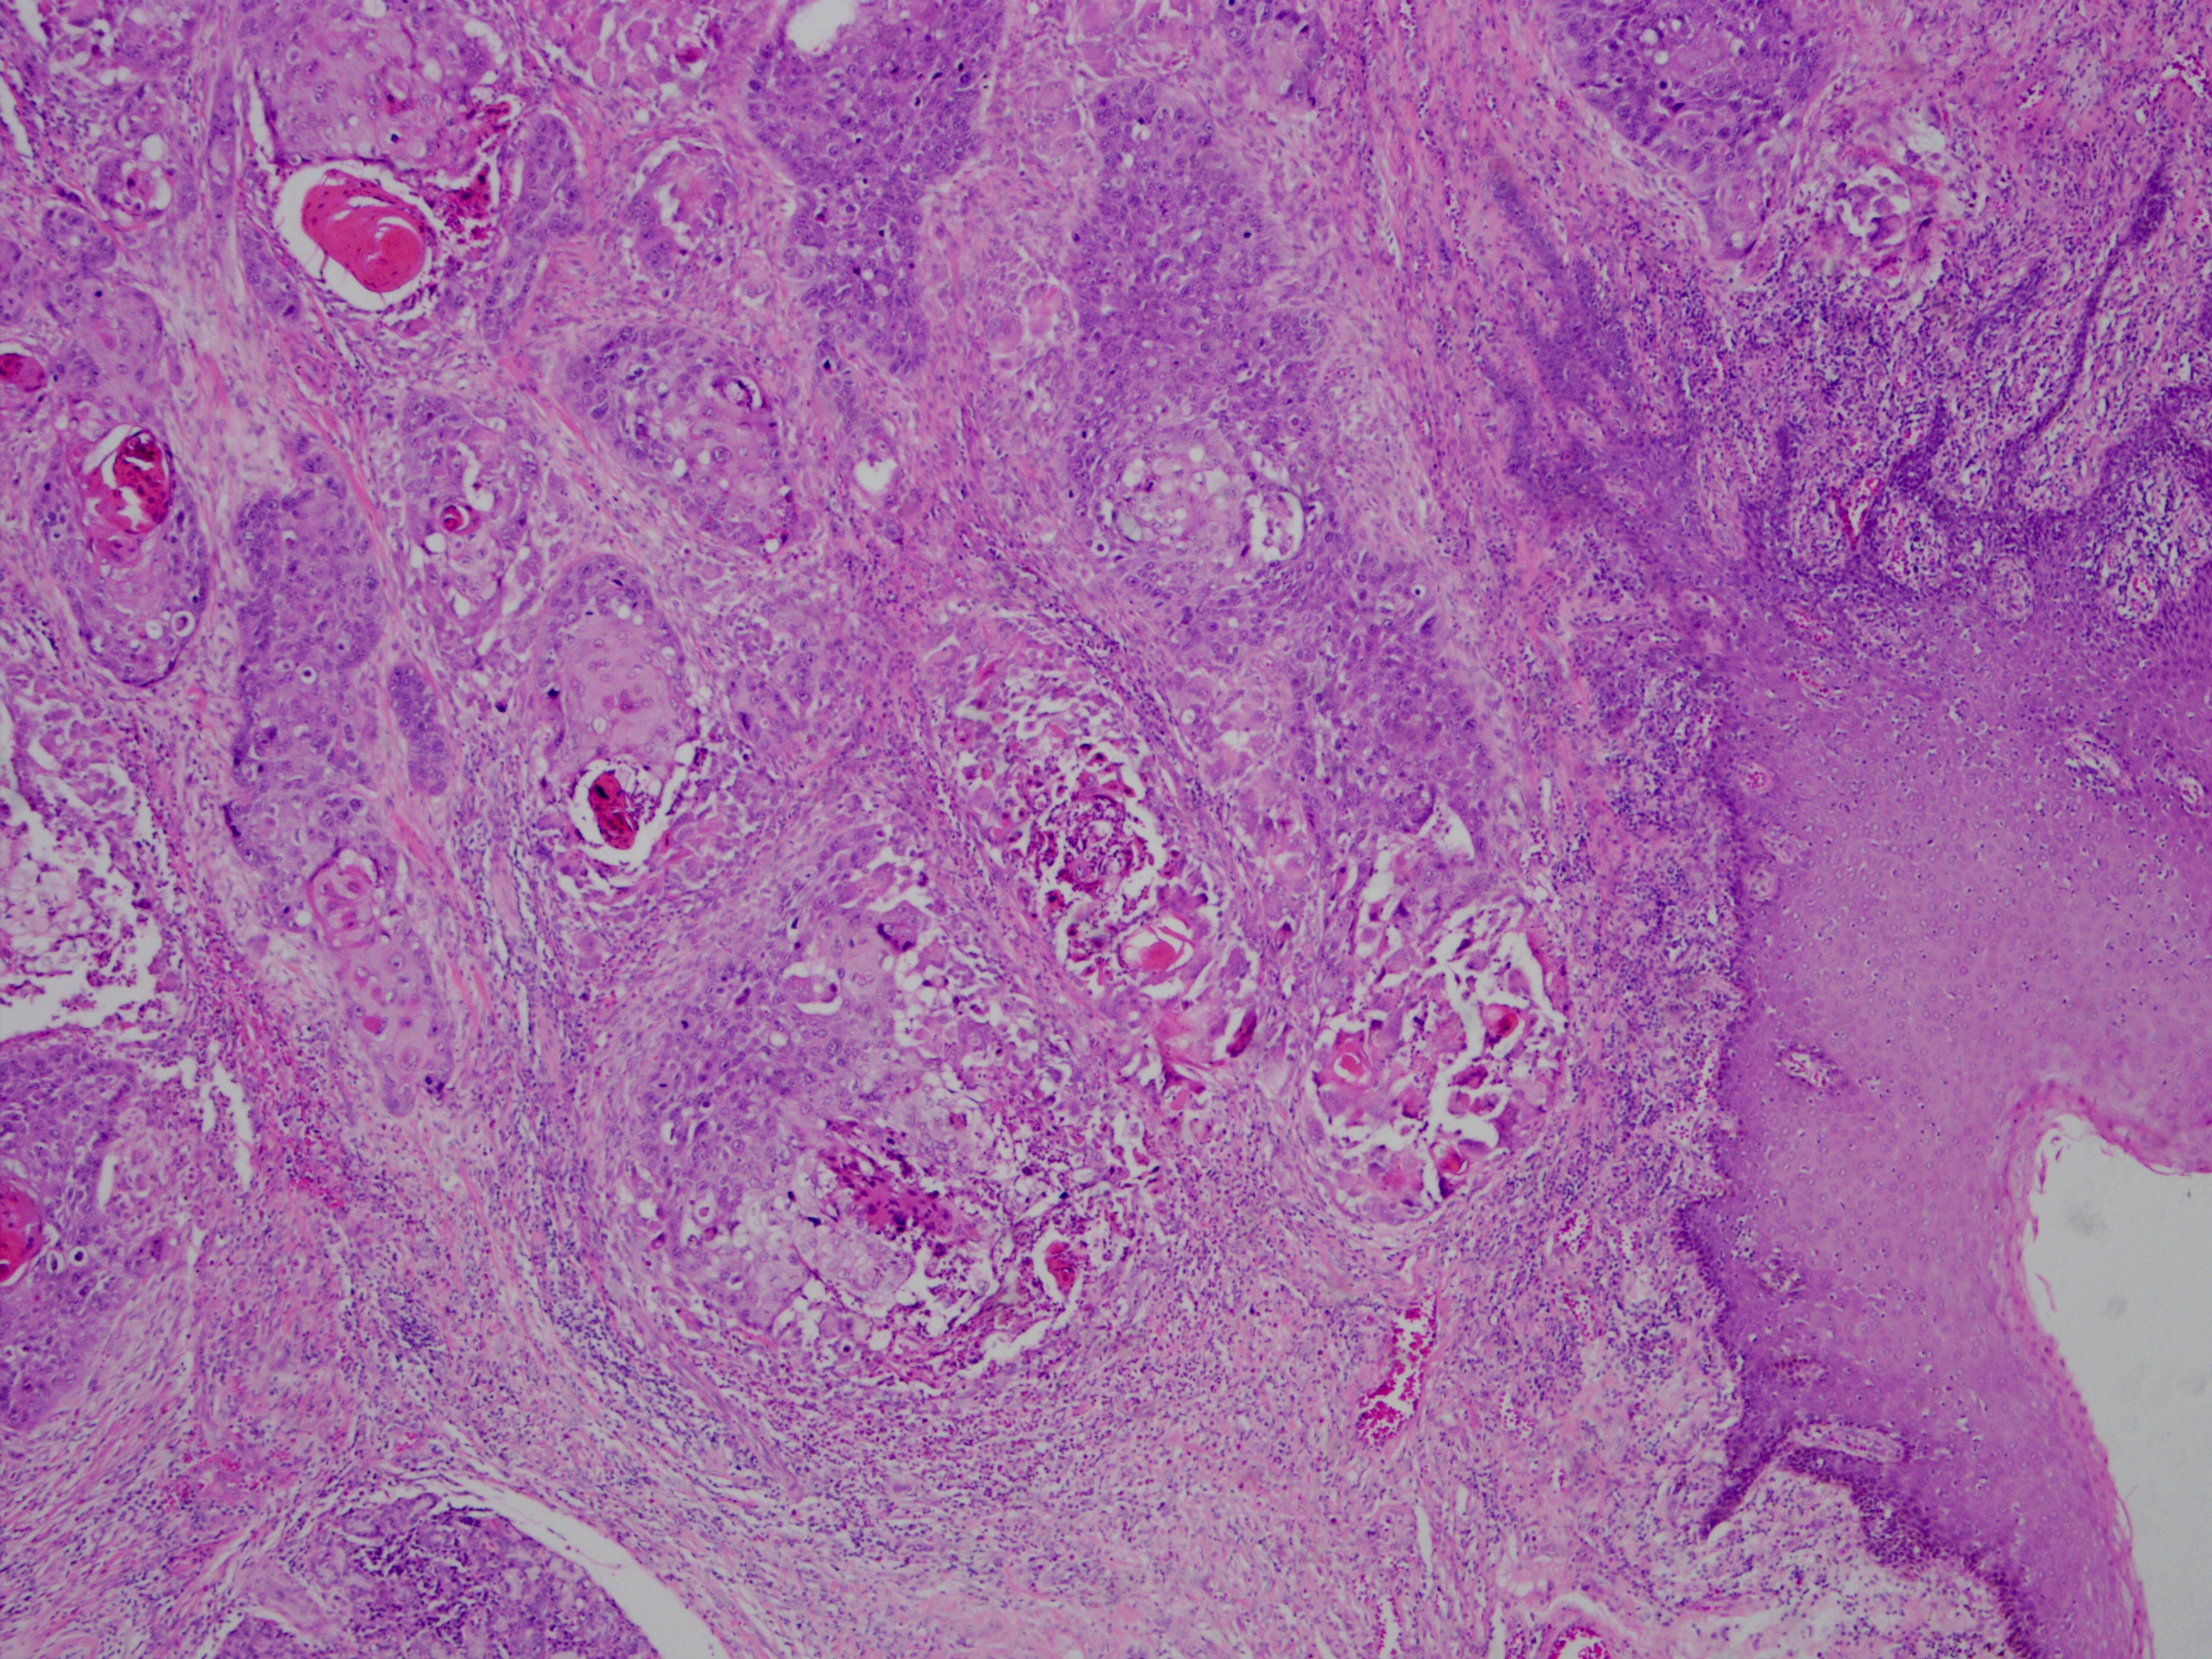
Image 1: H&E stain, 4x objective.
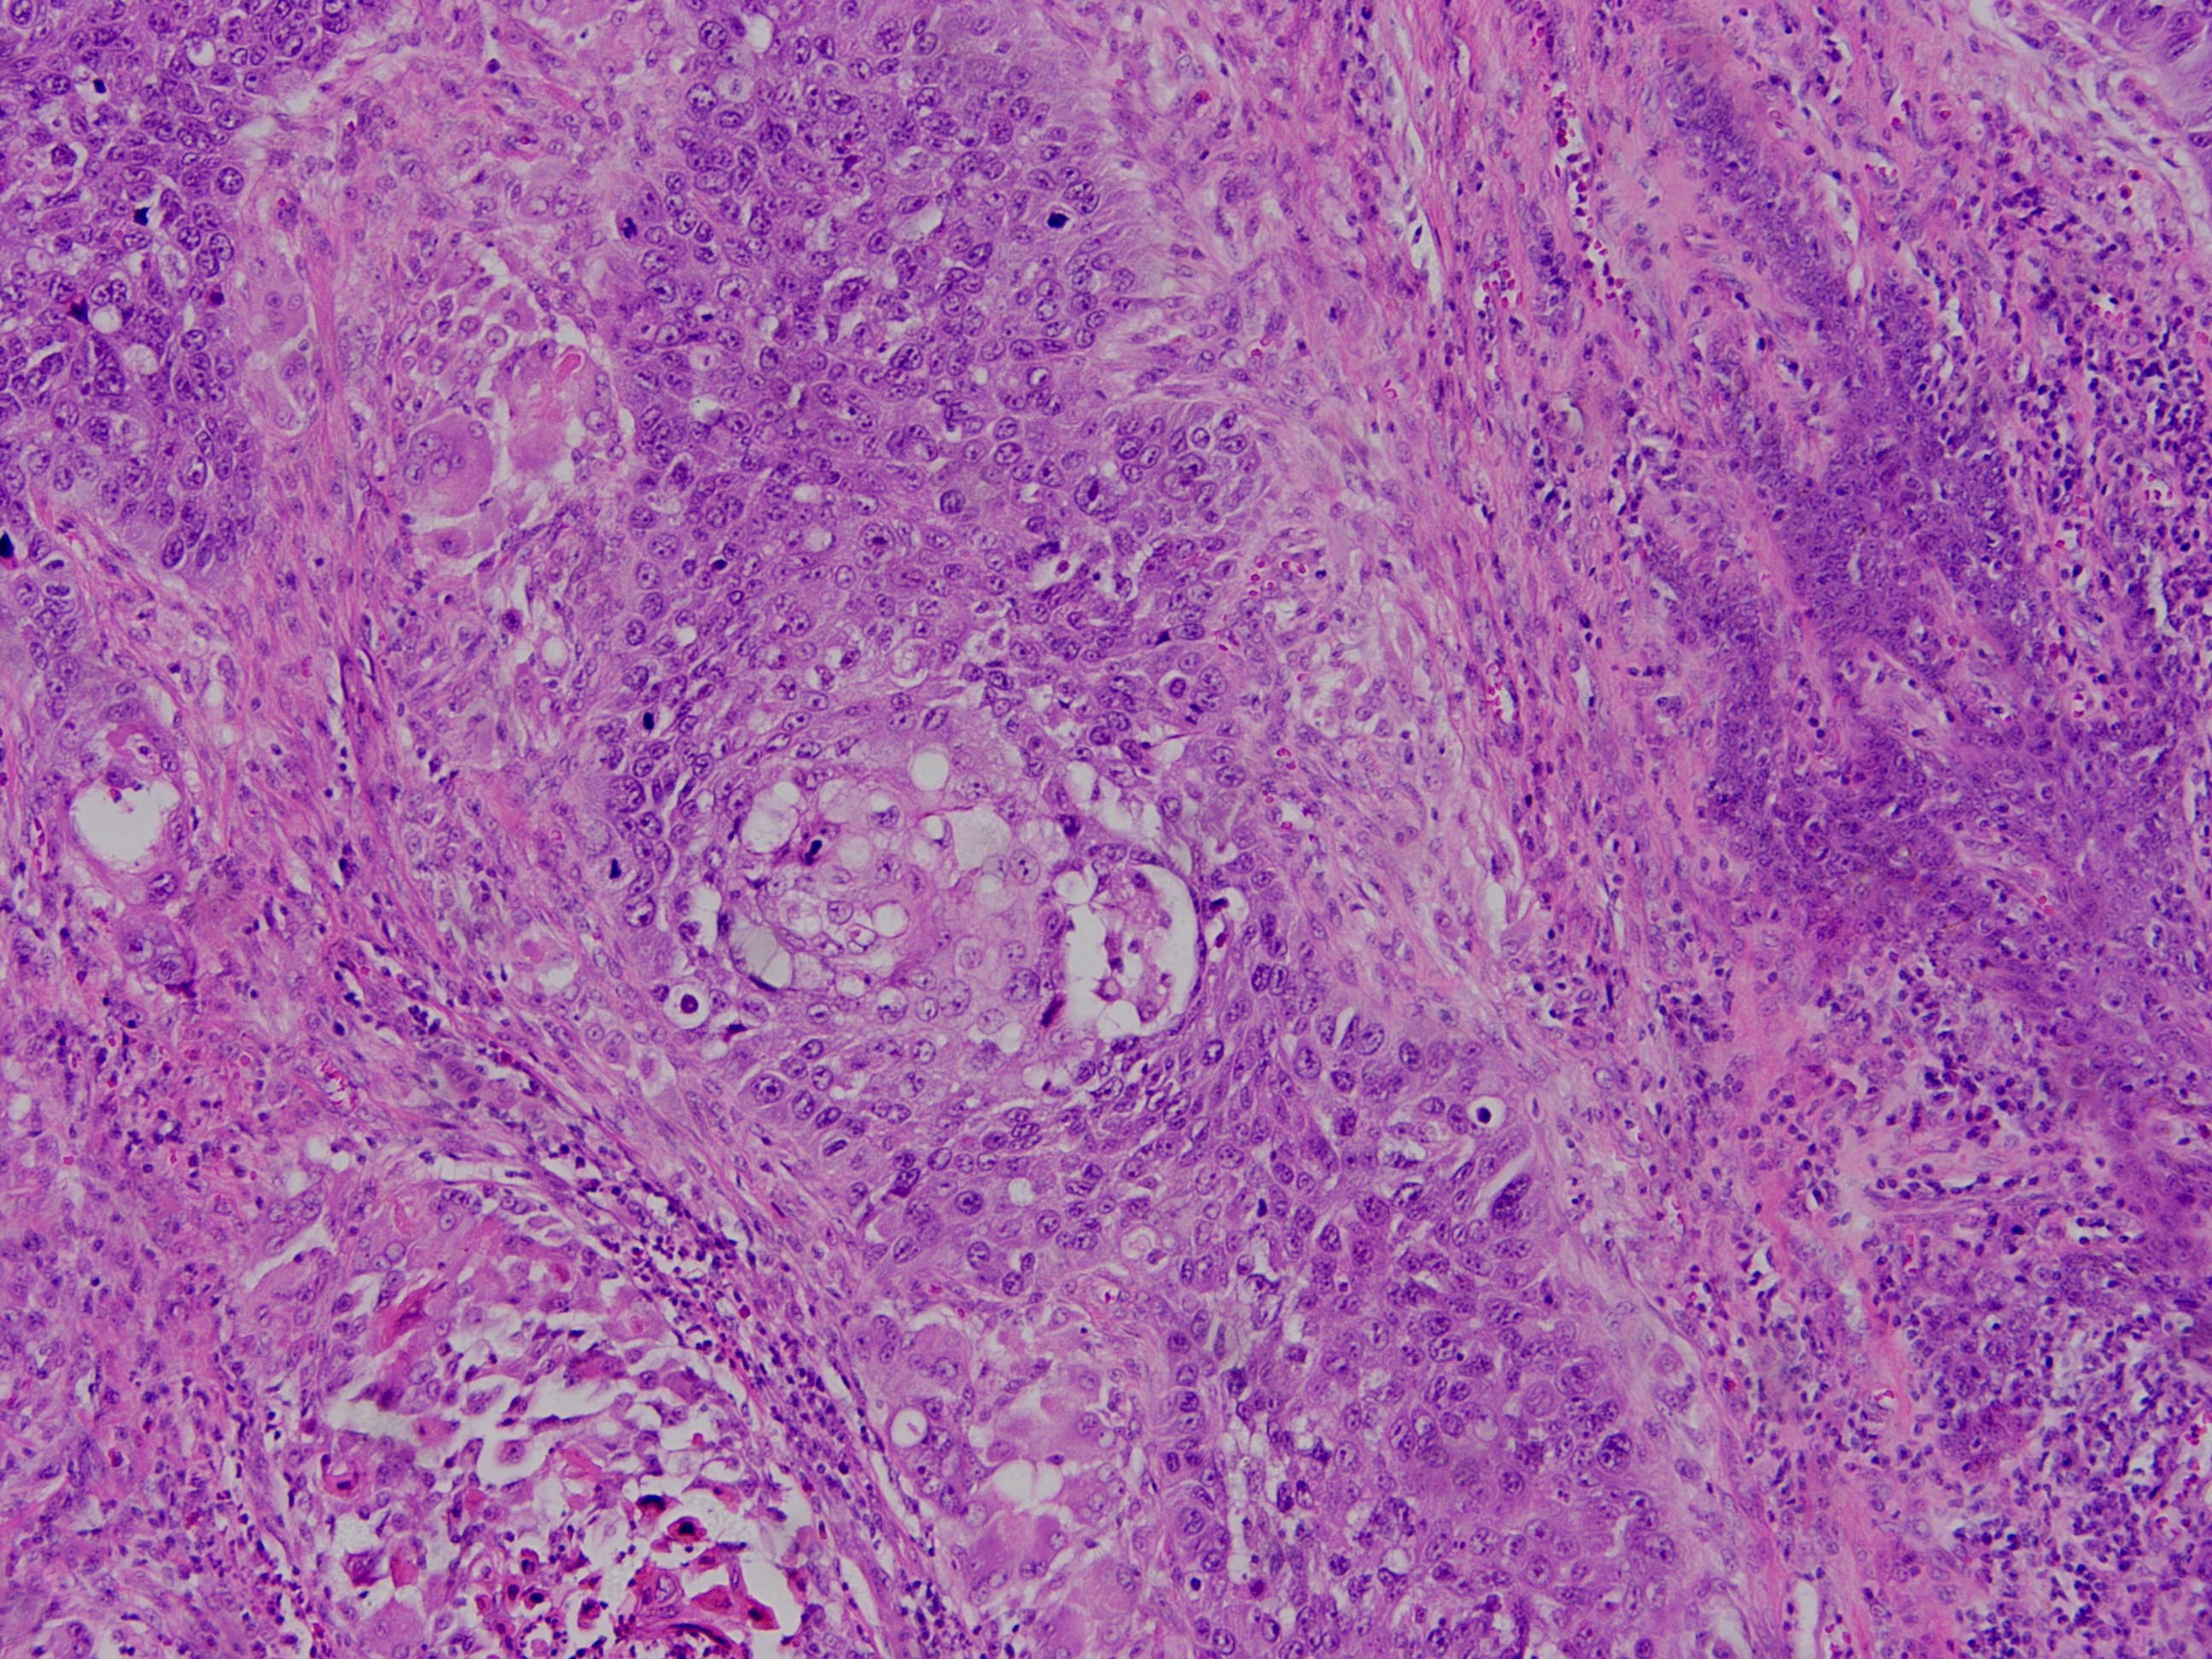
Image 2: H&E stain, 10x objective.
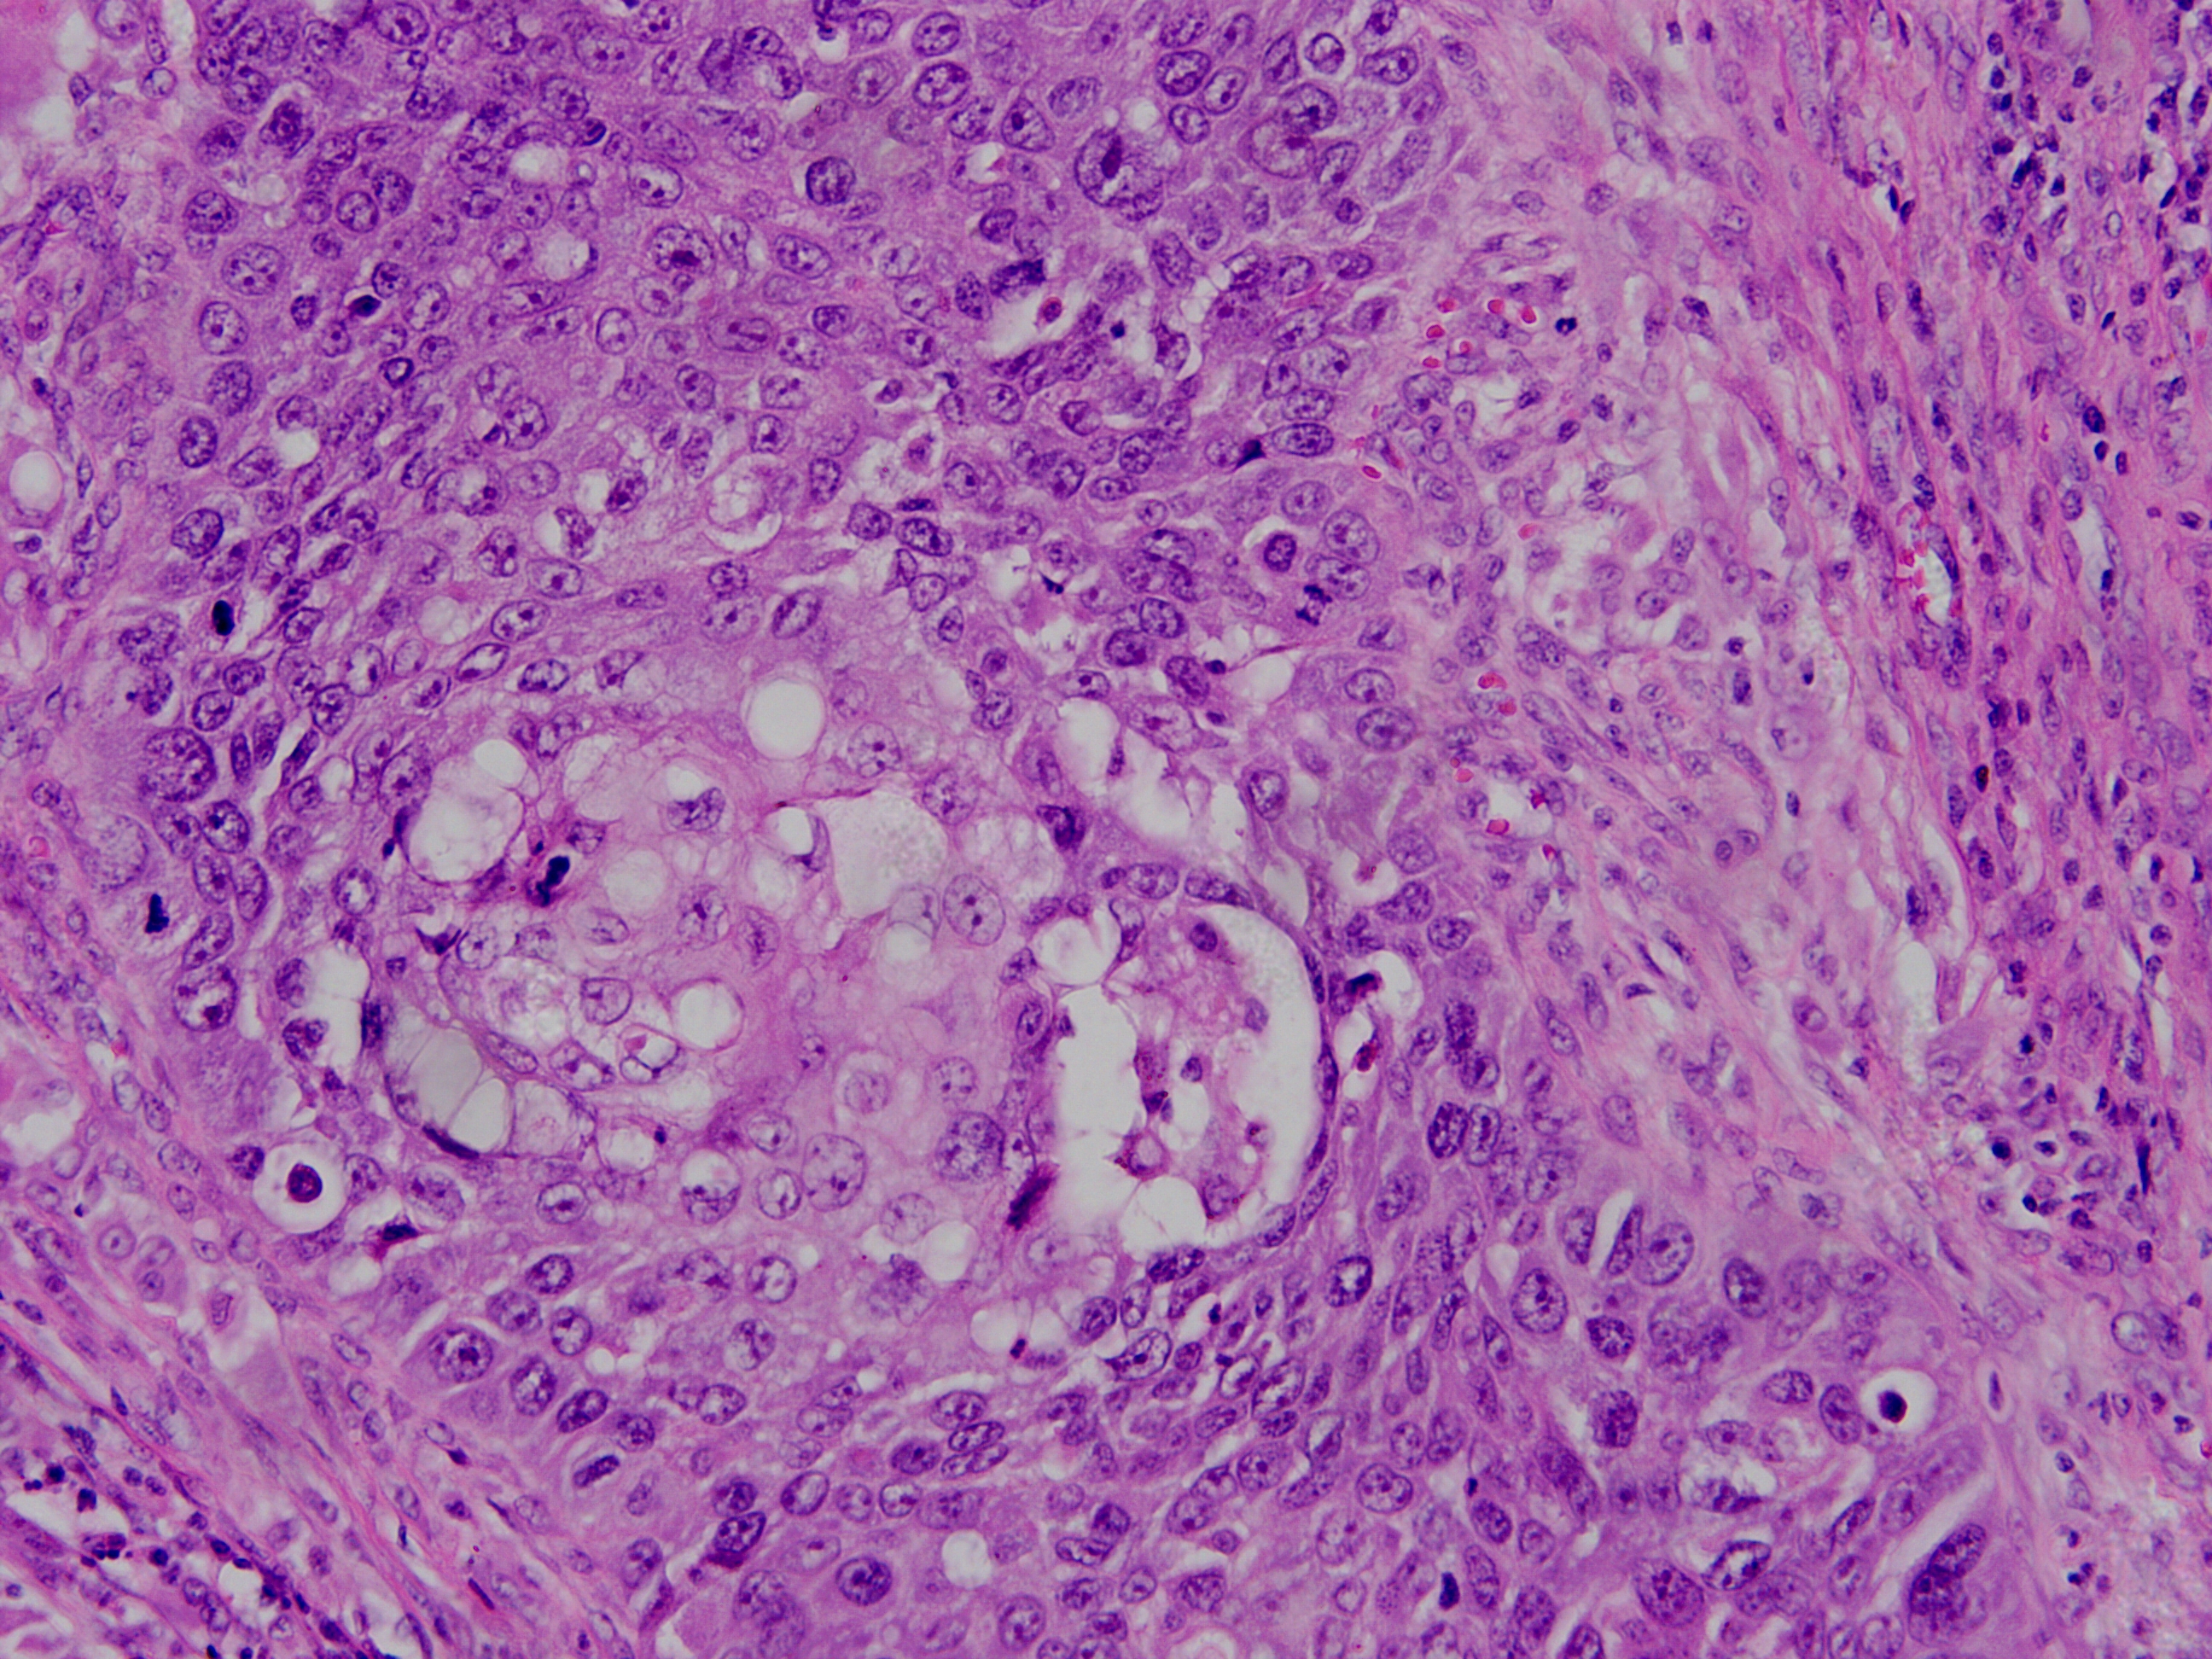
Image 3: H&E stain, 20x objective.
Hematoxylin and eosin section from the mouth or throat, with the tumor photographed through the microscope.
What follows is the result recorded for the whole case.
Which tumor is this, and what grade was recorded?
Squamous cell carcinoma (SCC), moderately differentiated.